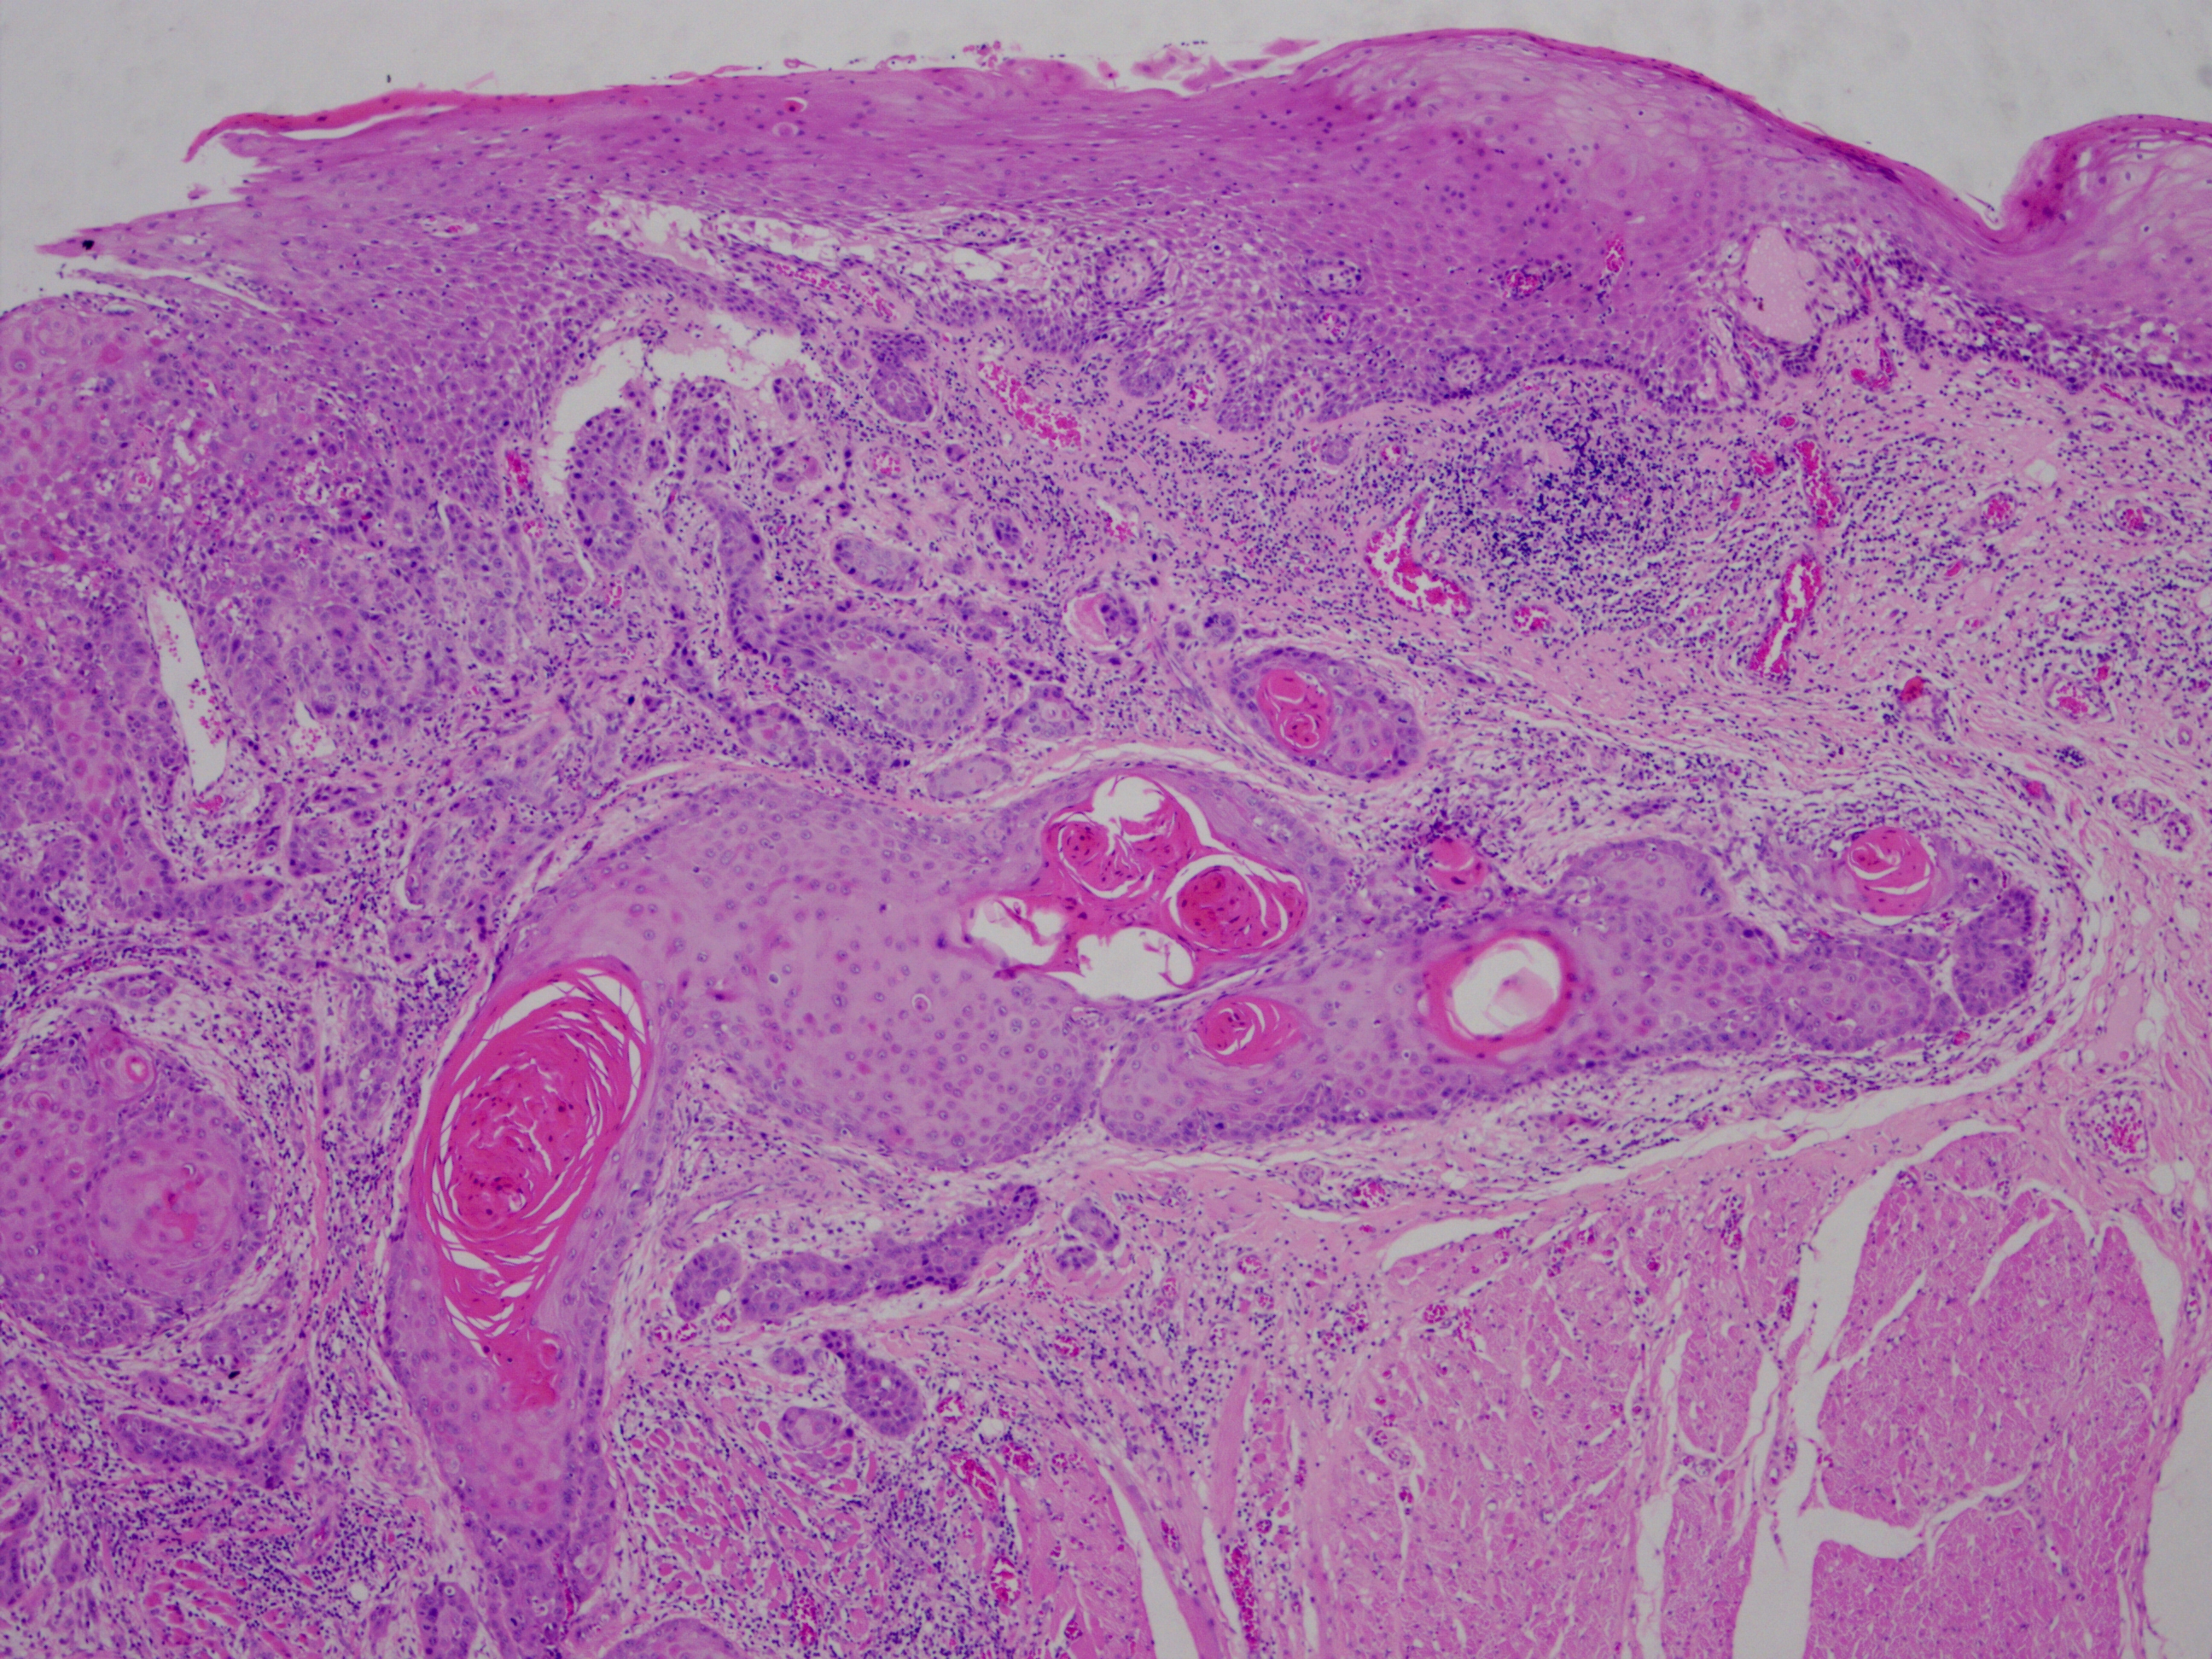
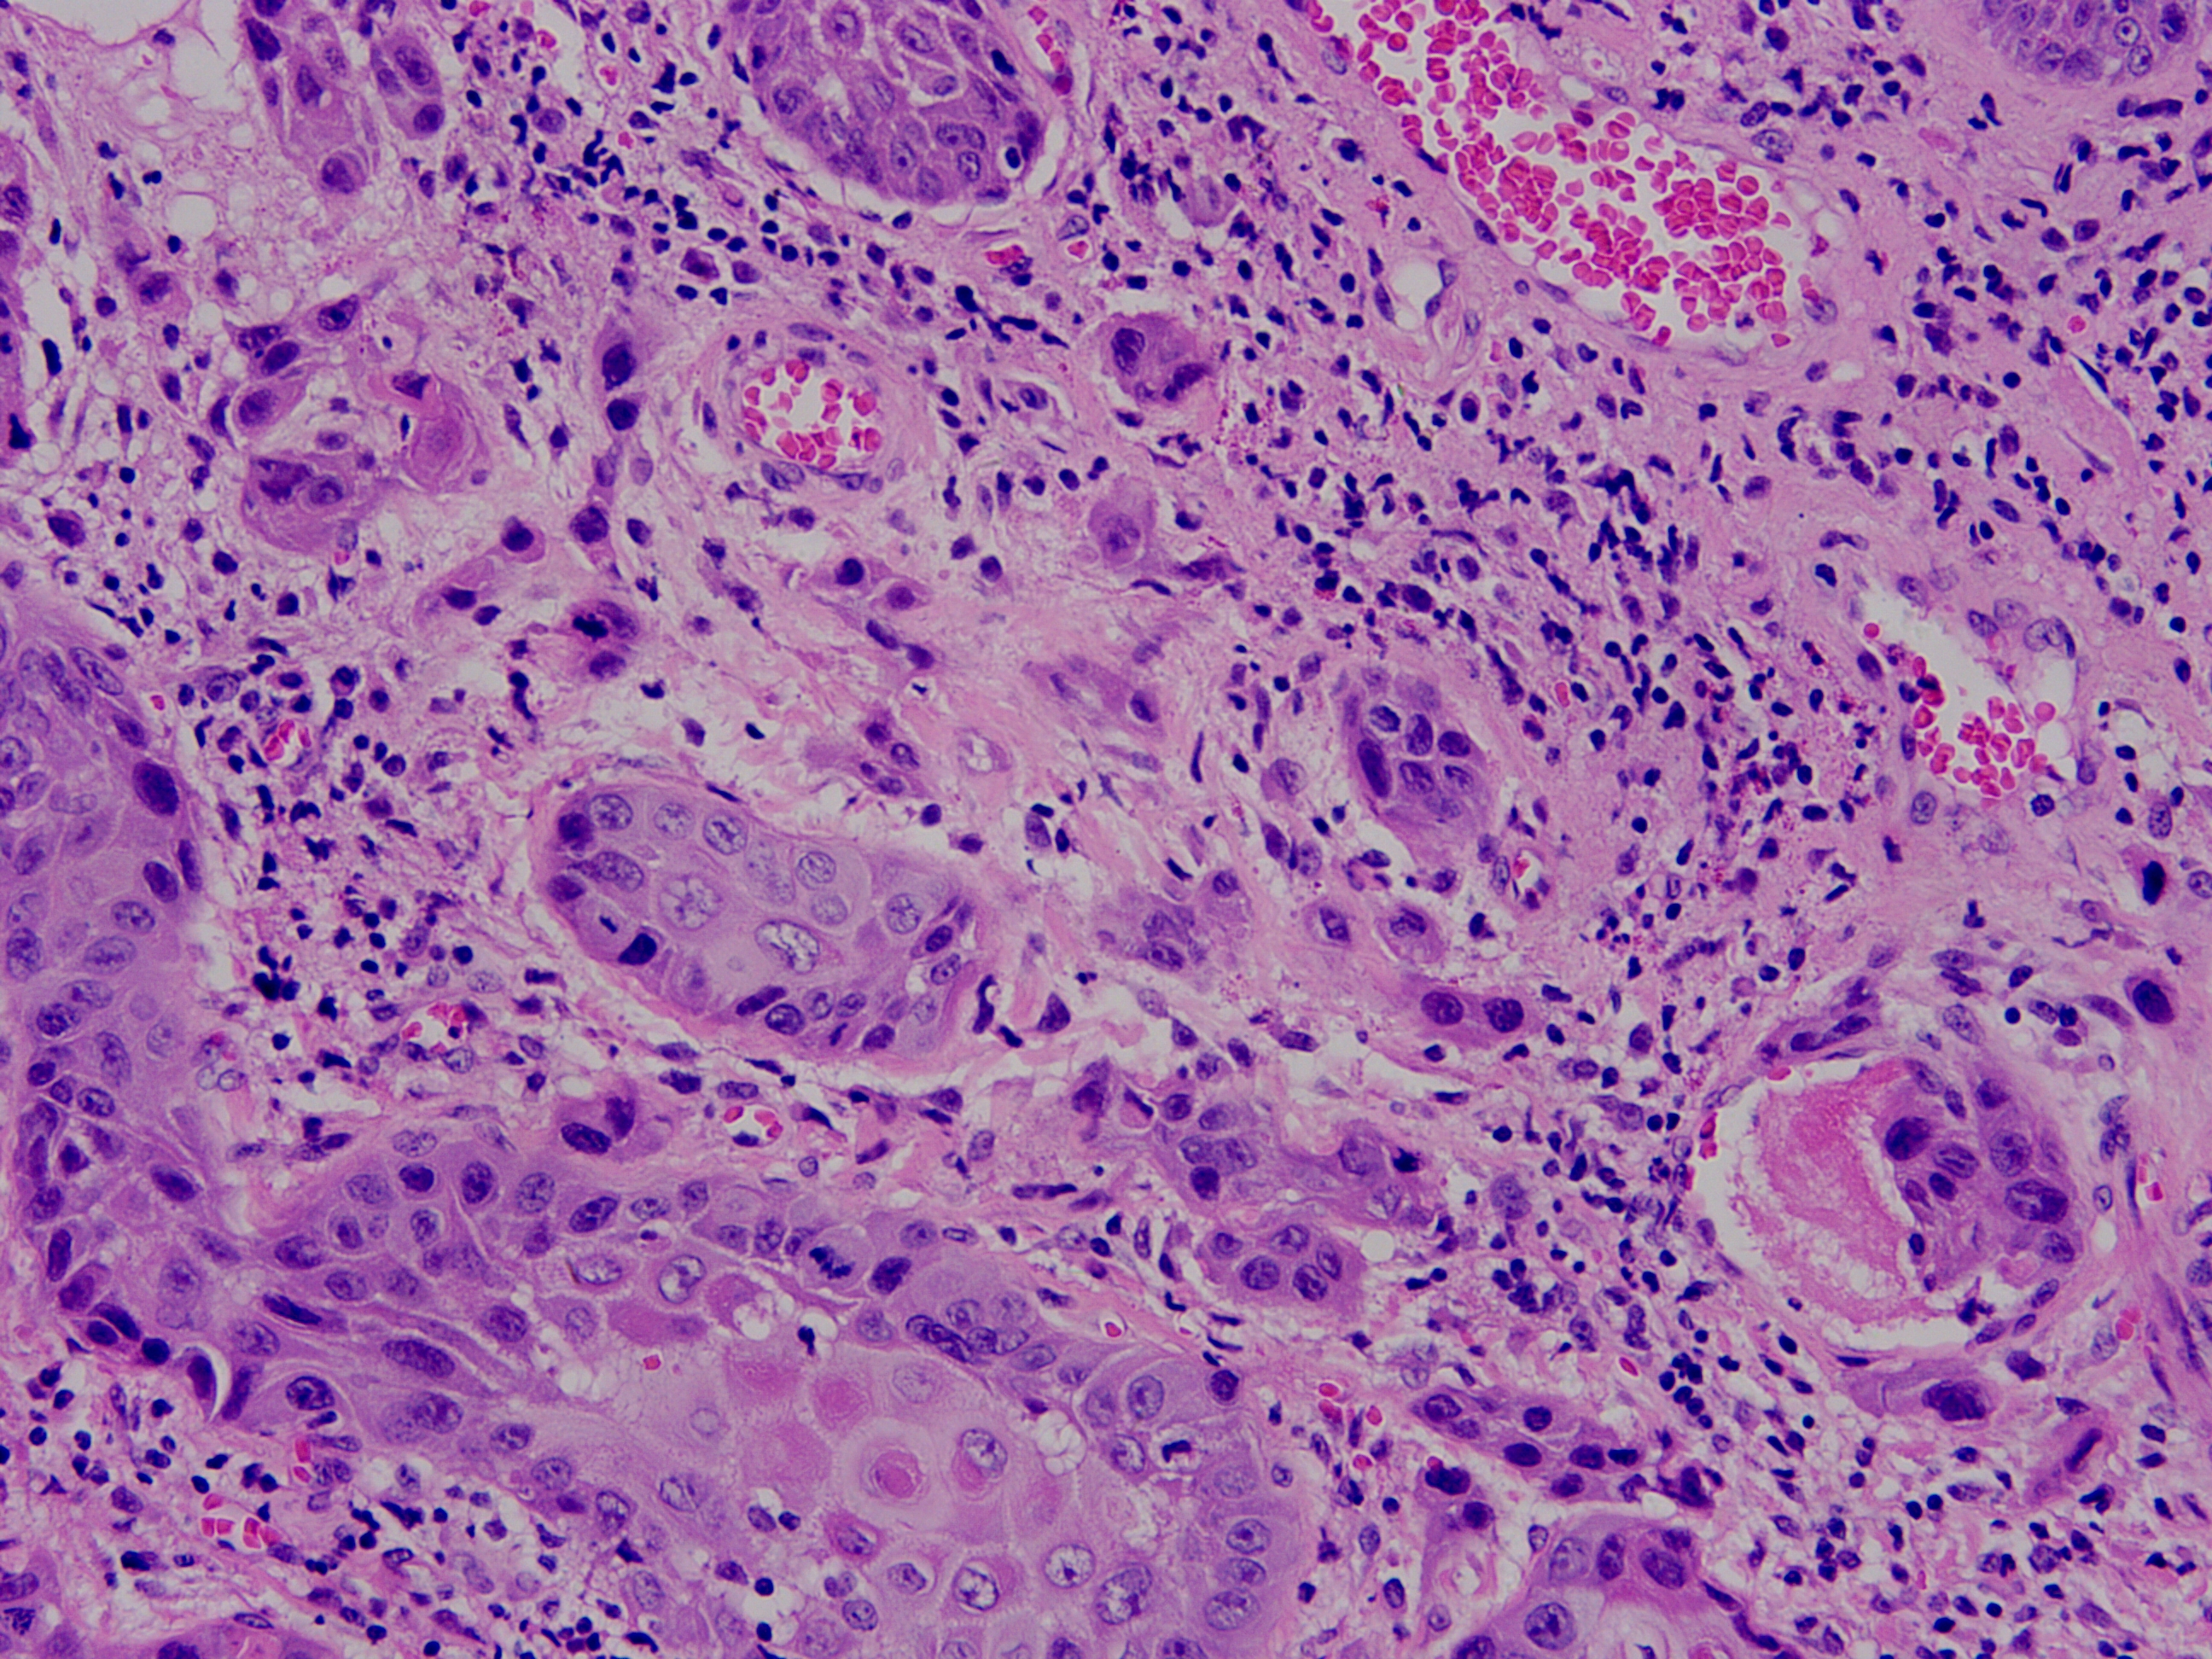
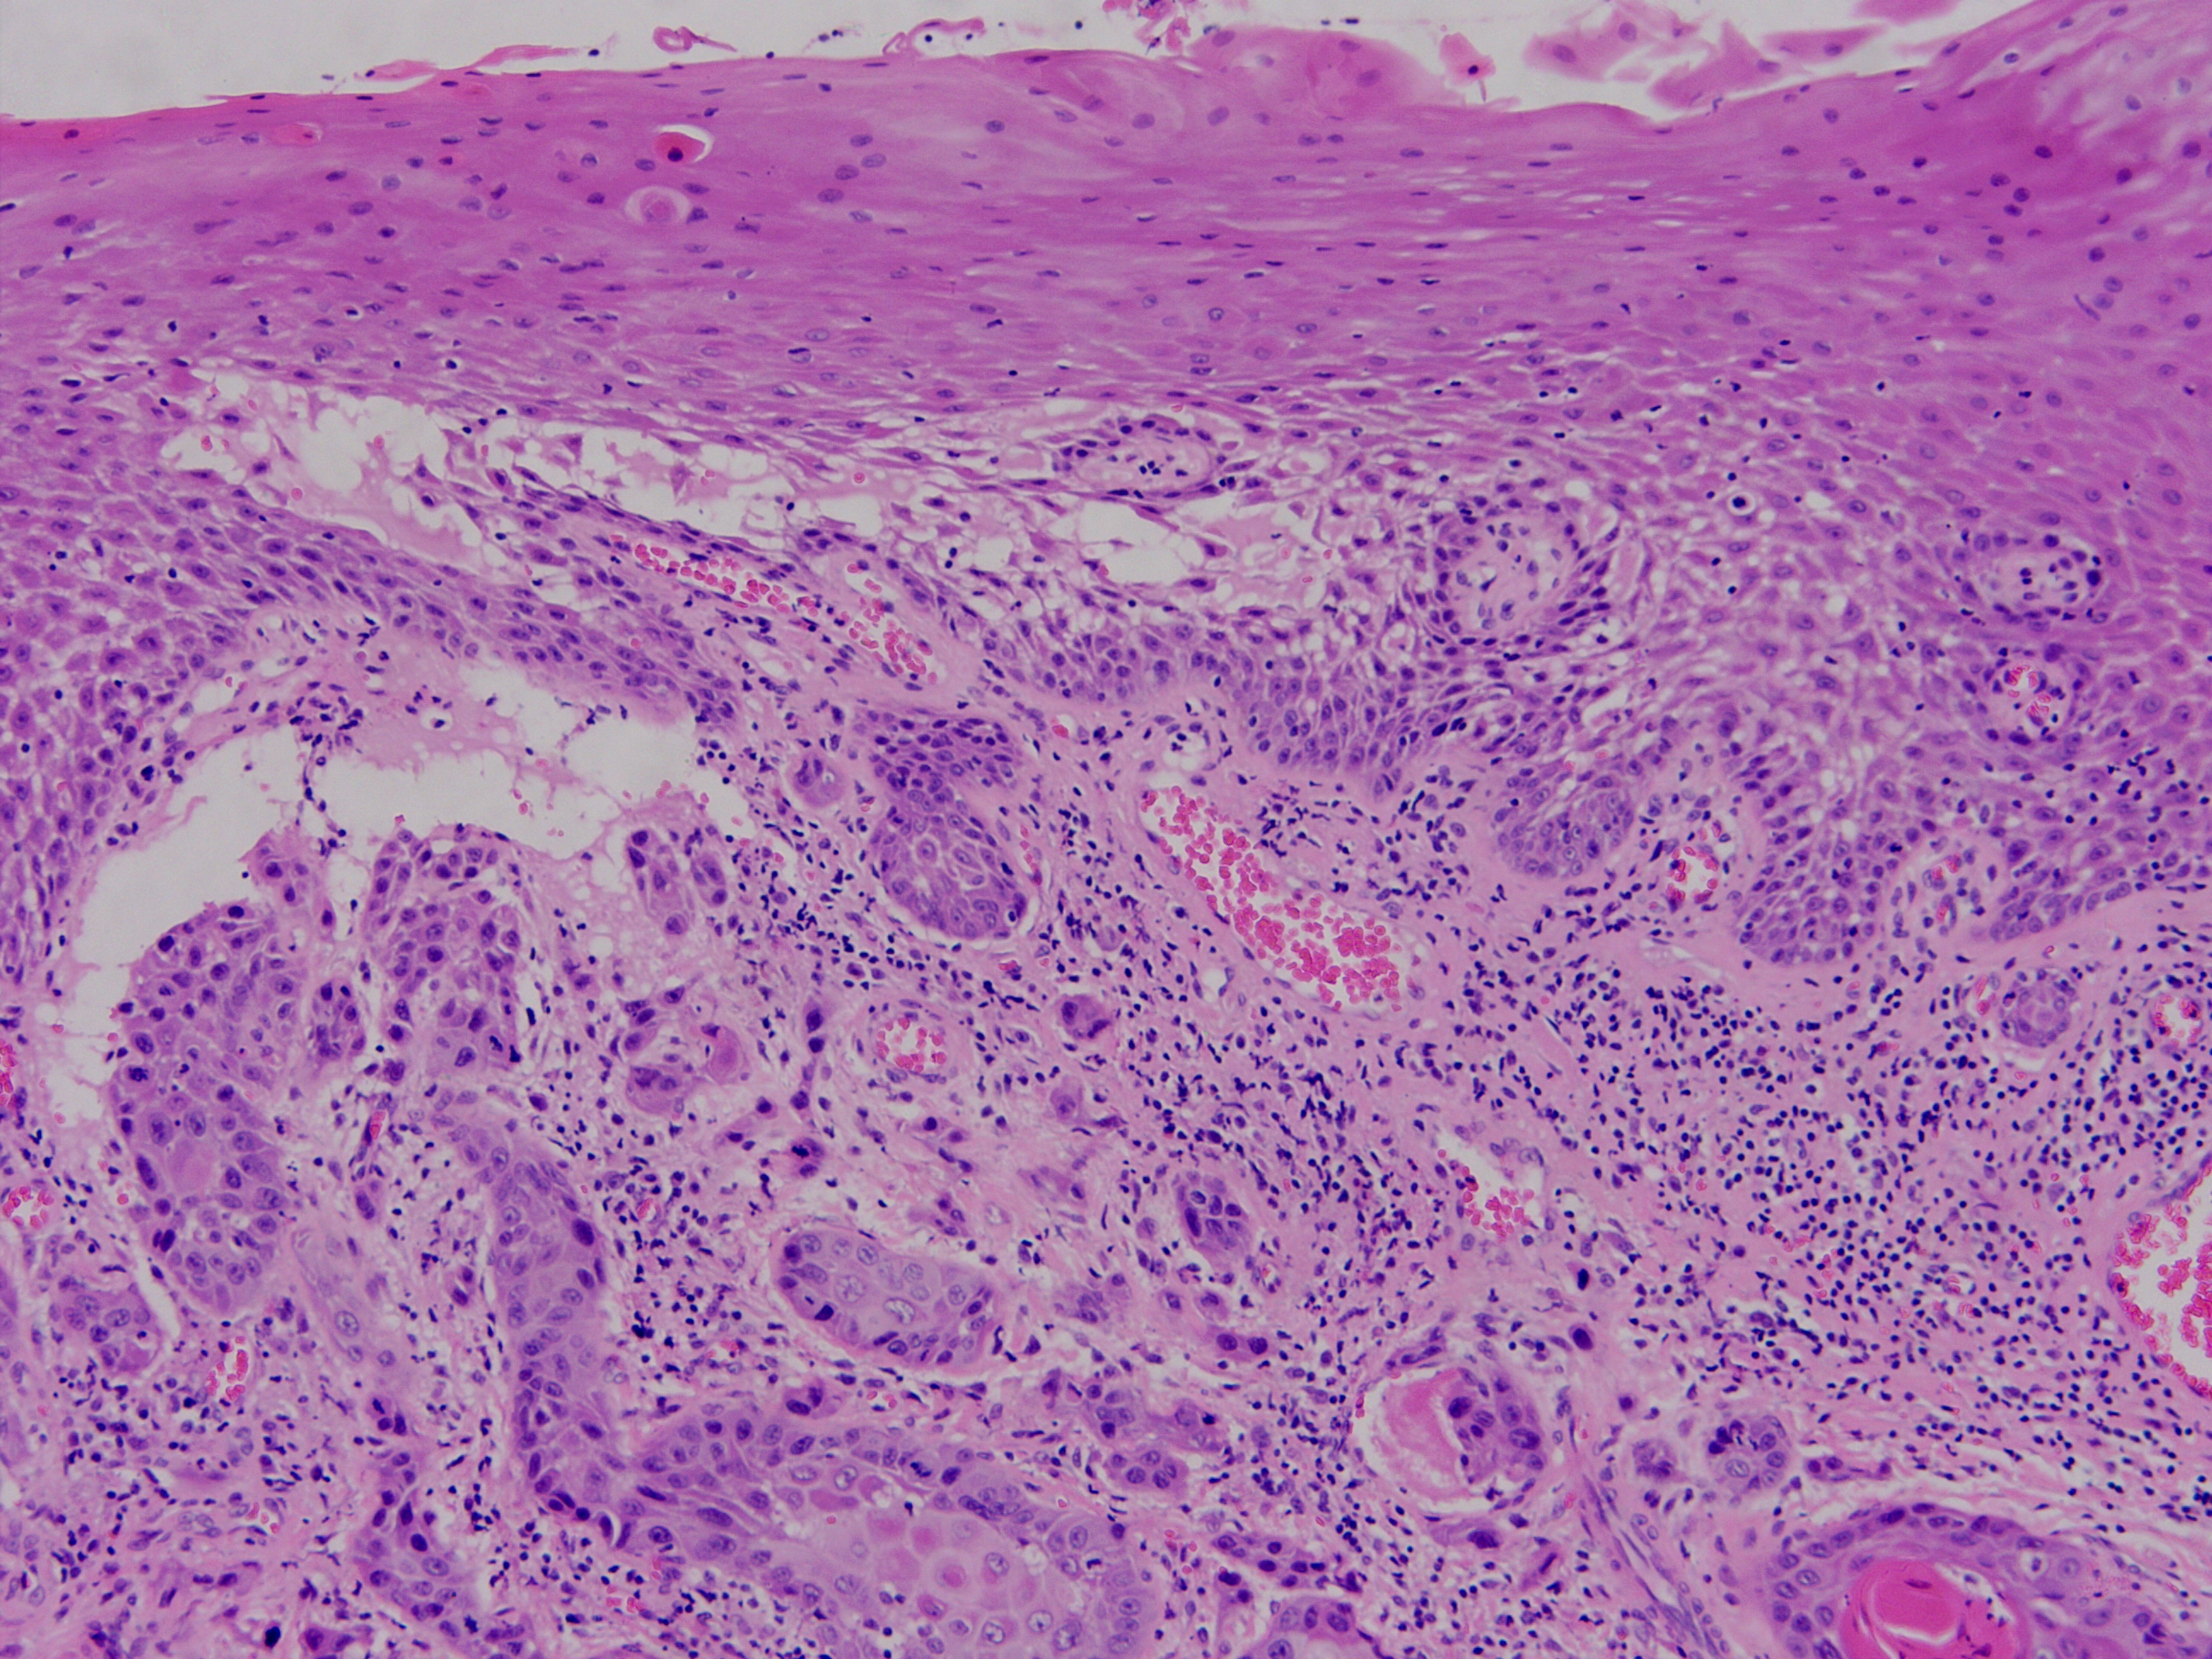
Paraffin section from the tongue, H&E: three microscope photos from the tumor at original magnifications of x40, x200 and x100, in that order.
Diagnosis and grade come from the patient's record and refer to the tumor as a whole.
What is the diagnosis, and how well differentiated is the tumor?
Moderately differentiated squamous cell carcinoma (G2).